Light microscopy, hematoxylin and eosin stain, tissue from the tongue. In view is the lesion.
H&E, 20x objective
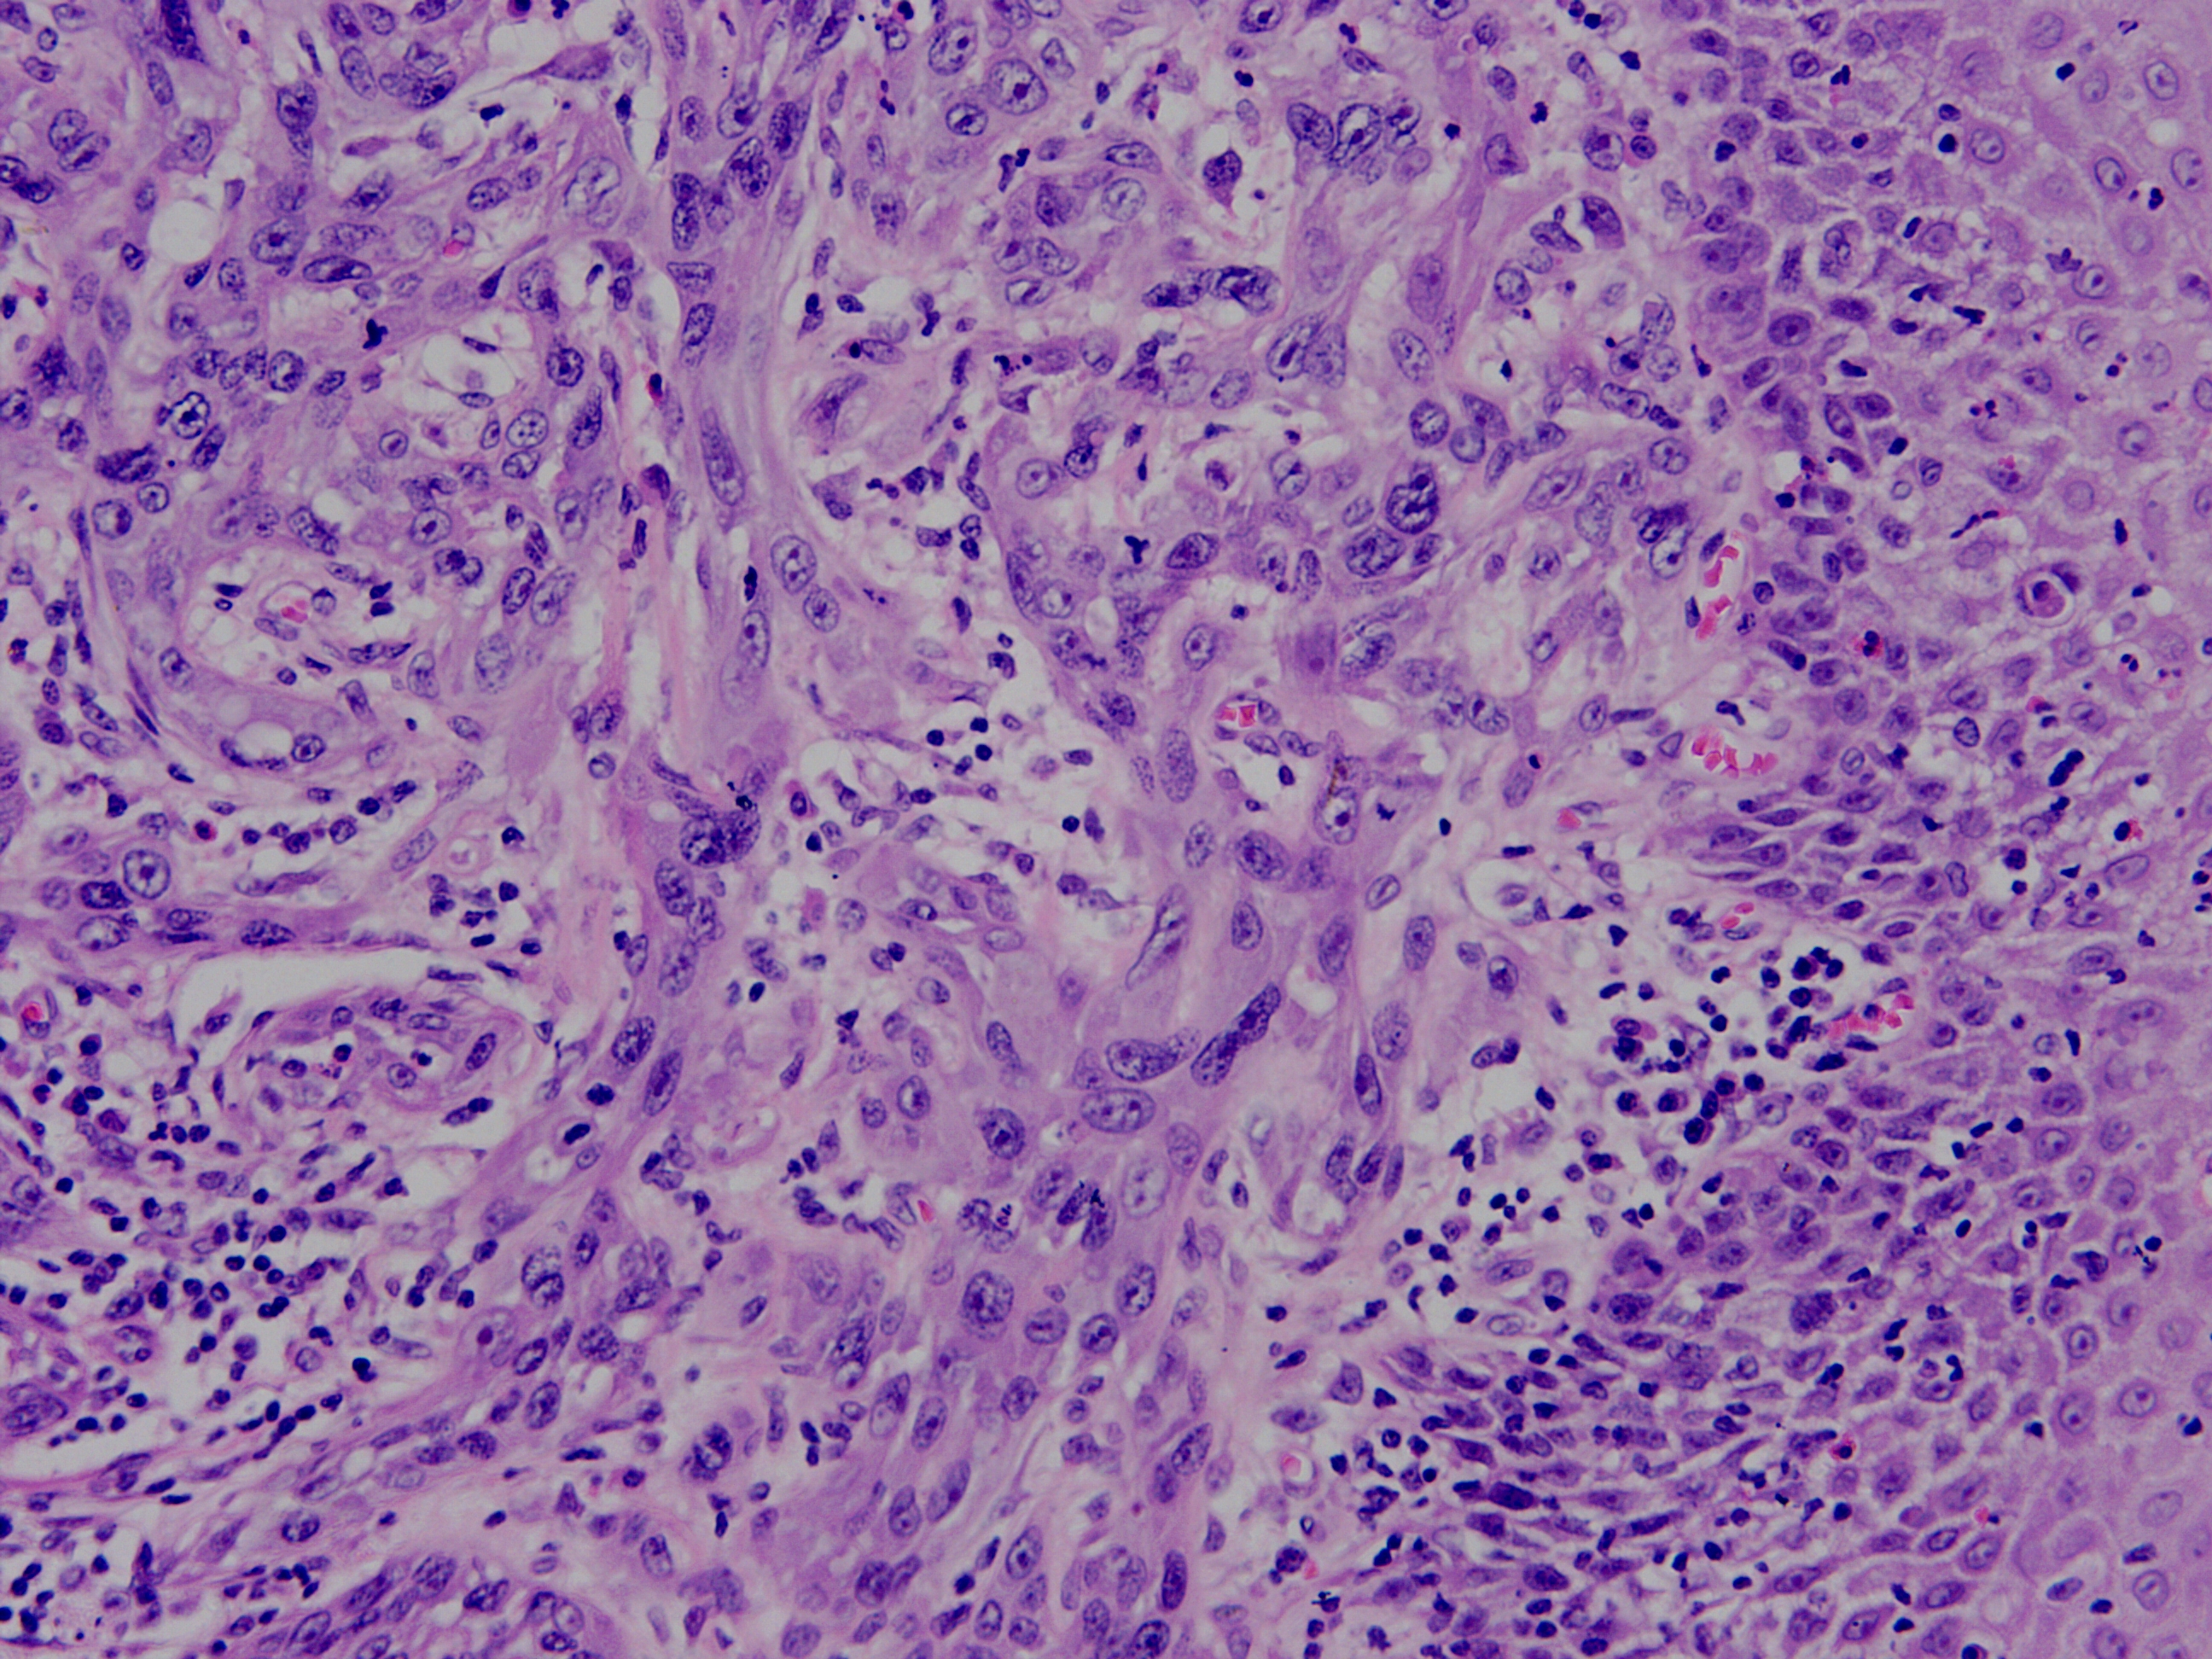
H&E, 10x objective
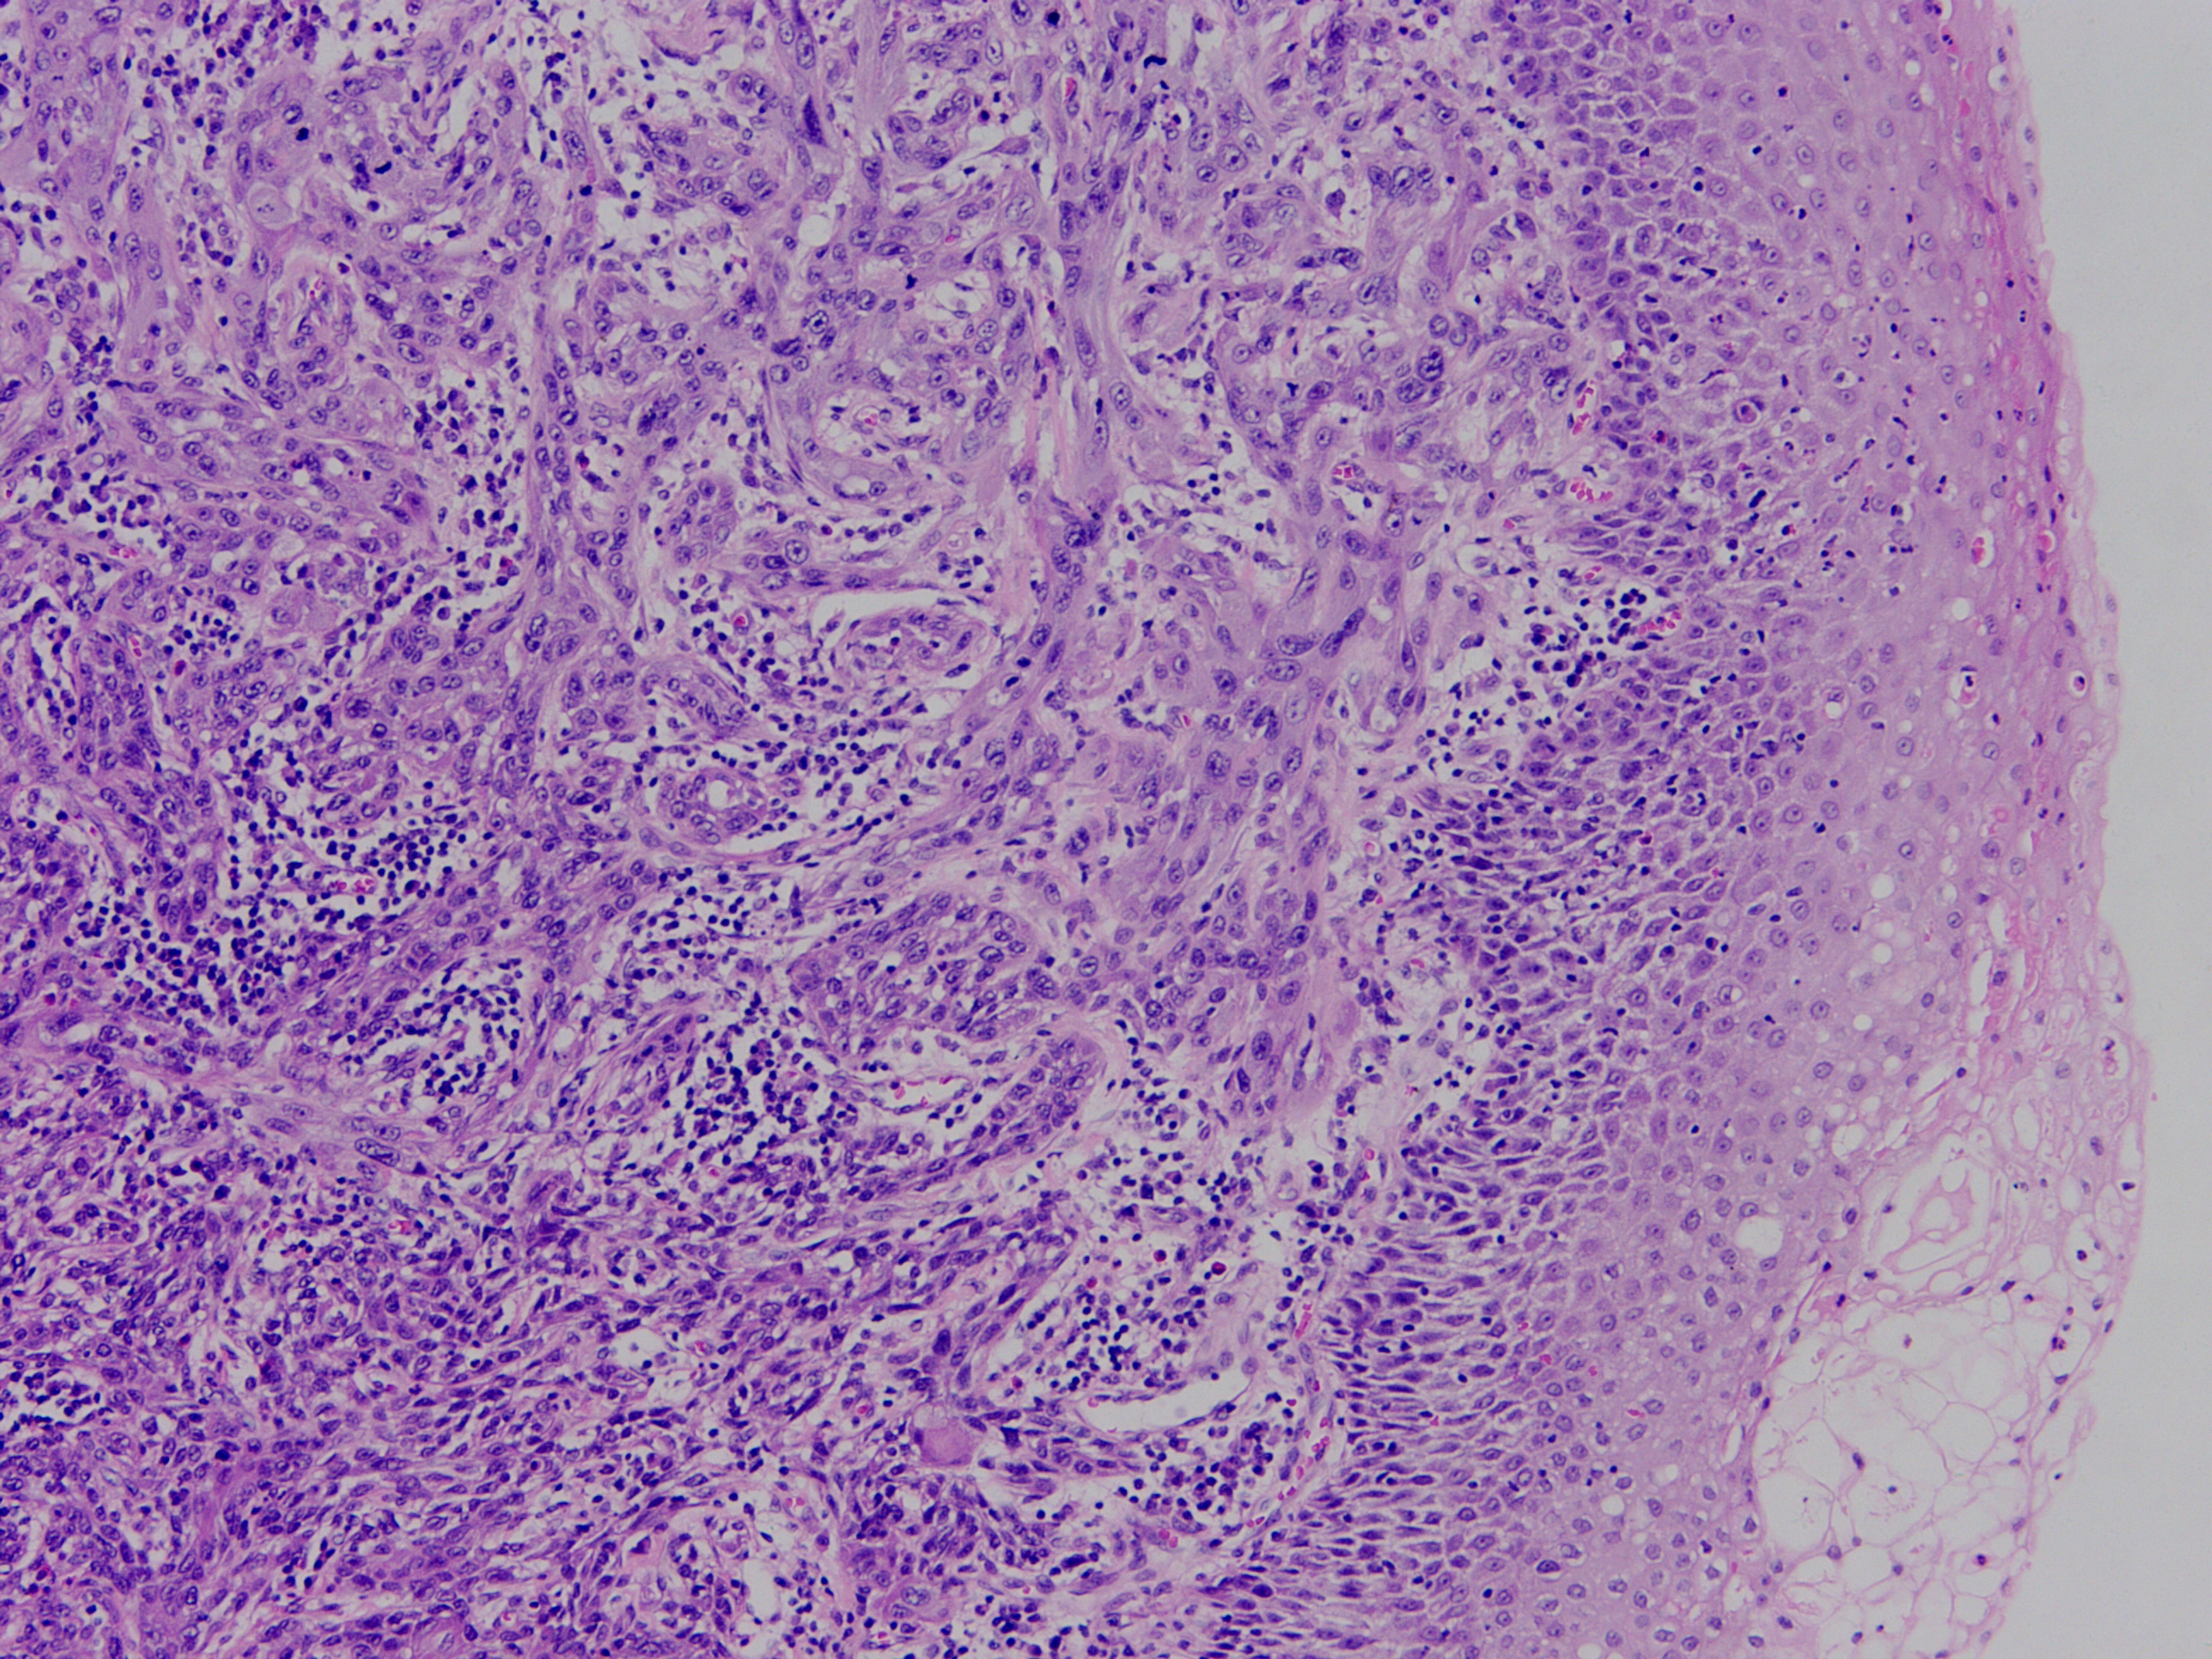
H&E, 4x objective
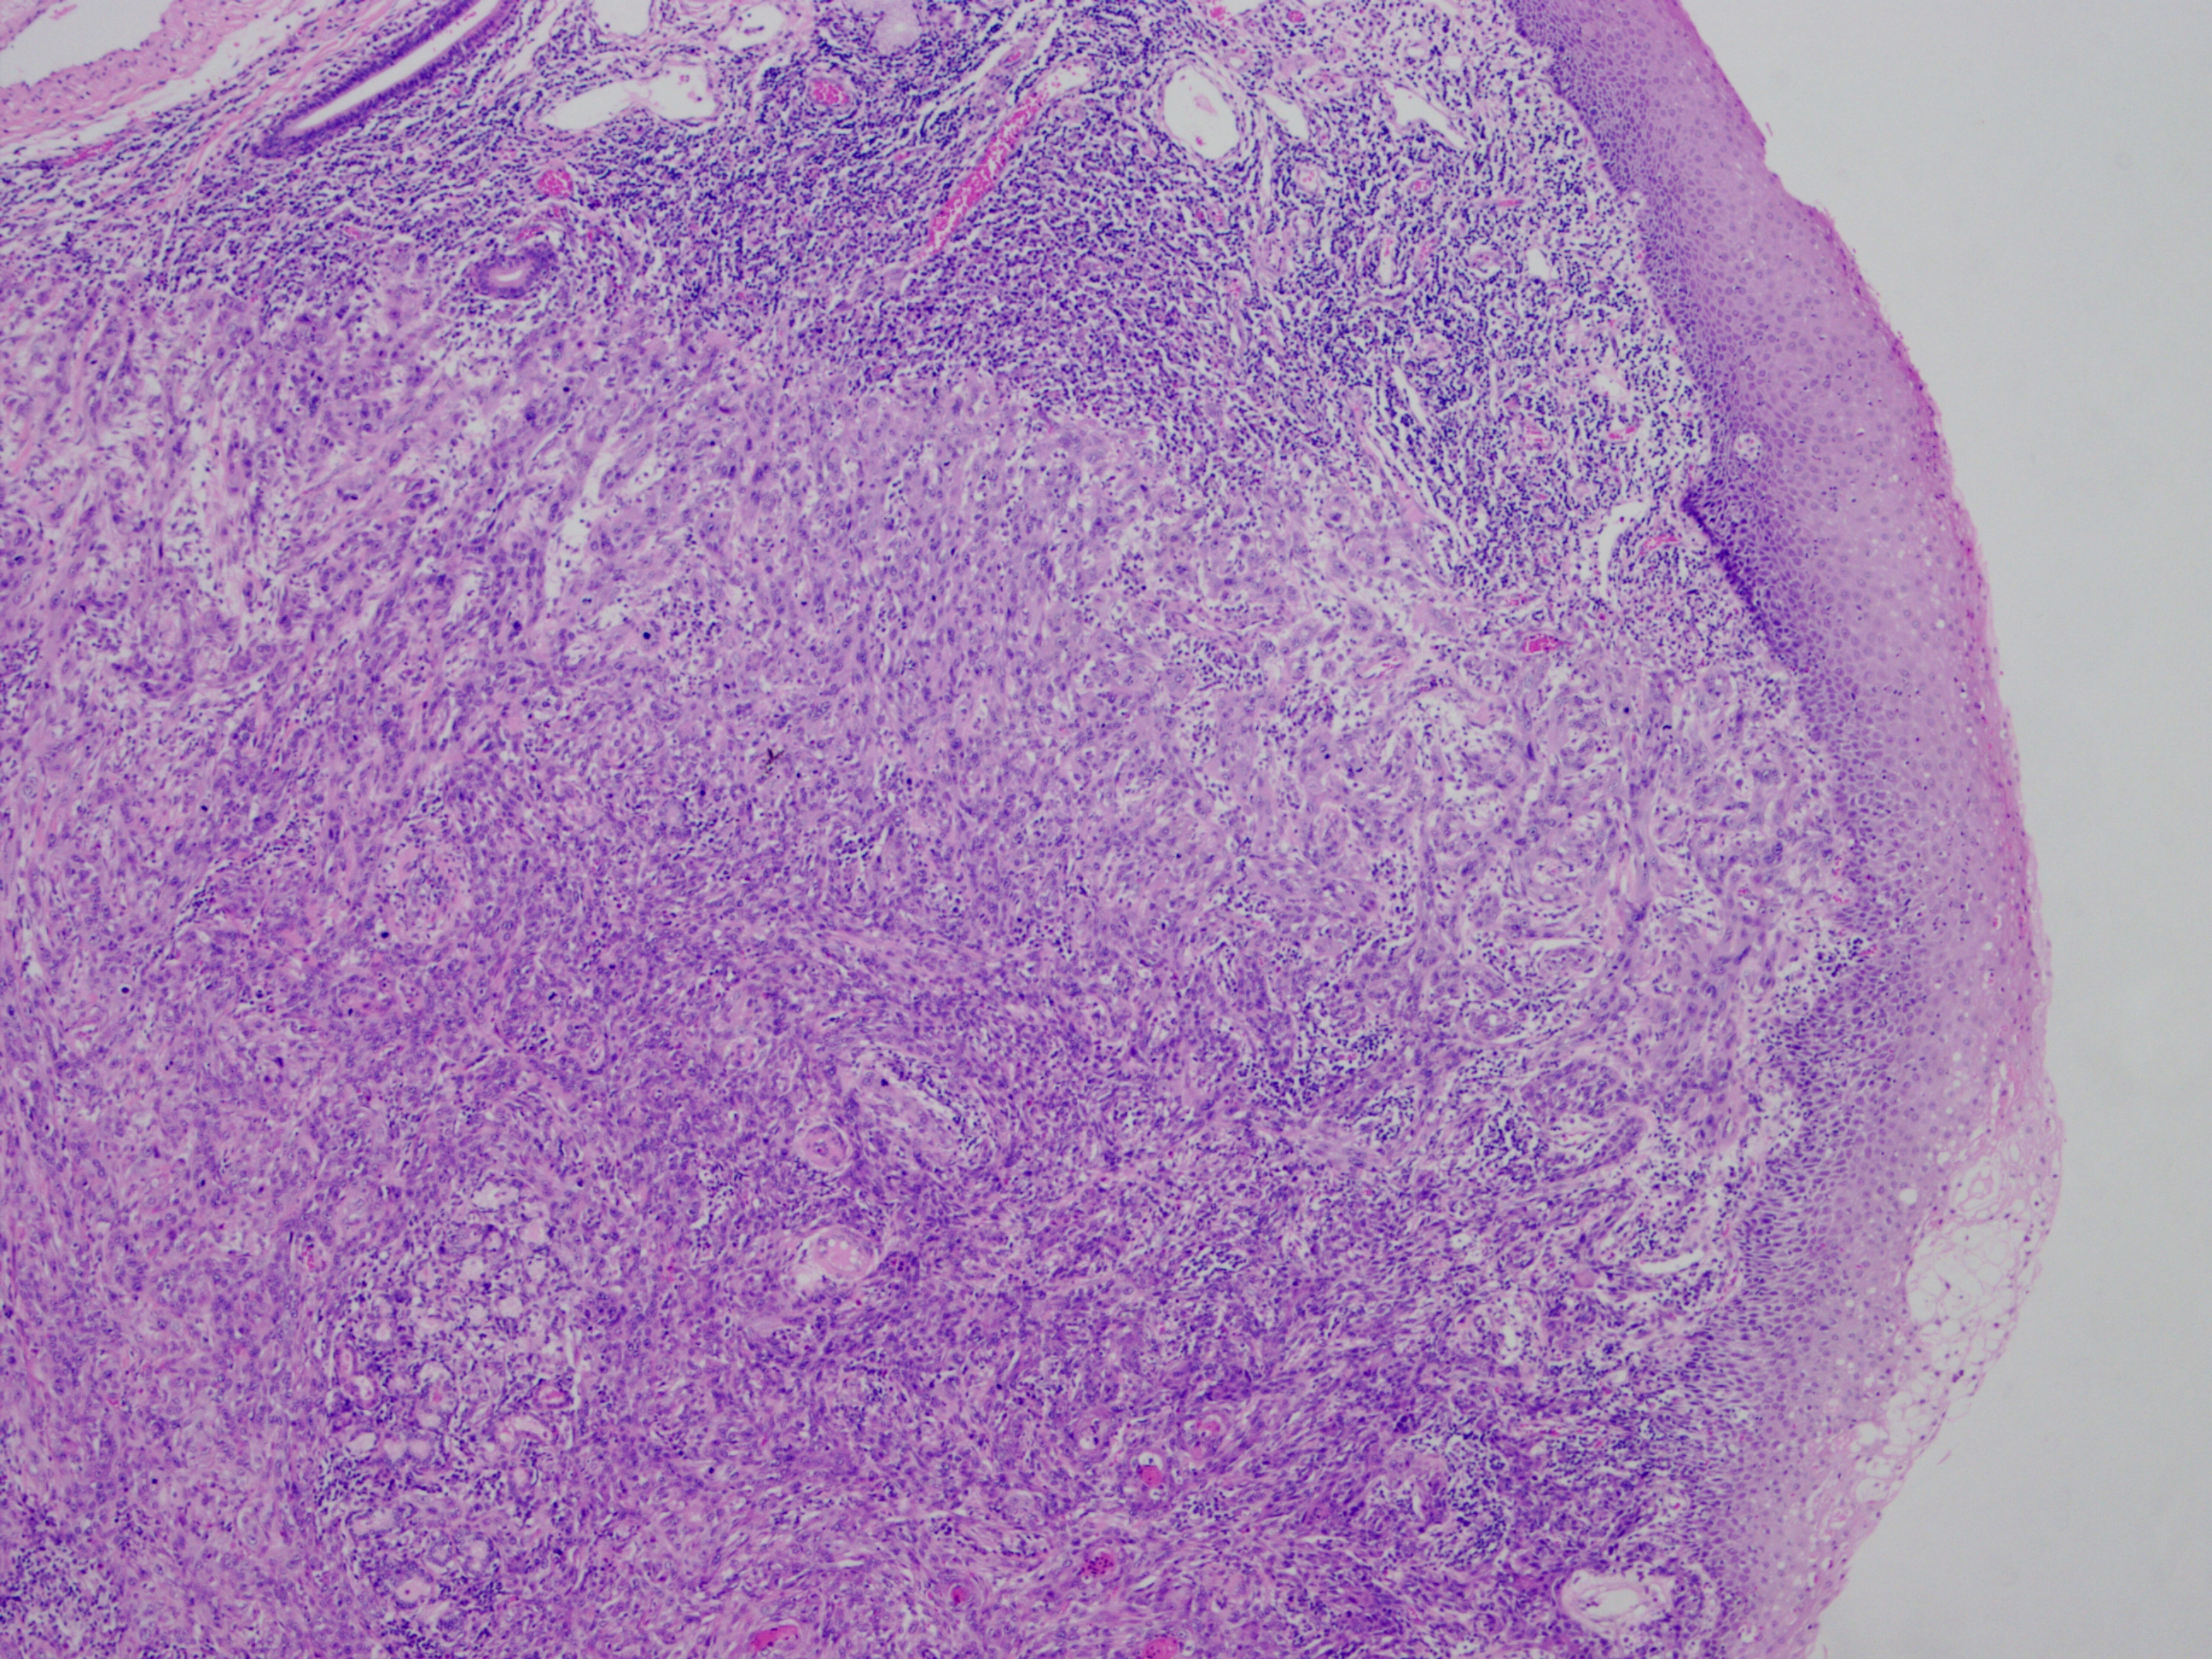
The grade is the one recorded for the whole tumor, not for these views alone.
Diagnosis: squamous cell carcinoma
Histologic grade: poorly differentiated